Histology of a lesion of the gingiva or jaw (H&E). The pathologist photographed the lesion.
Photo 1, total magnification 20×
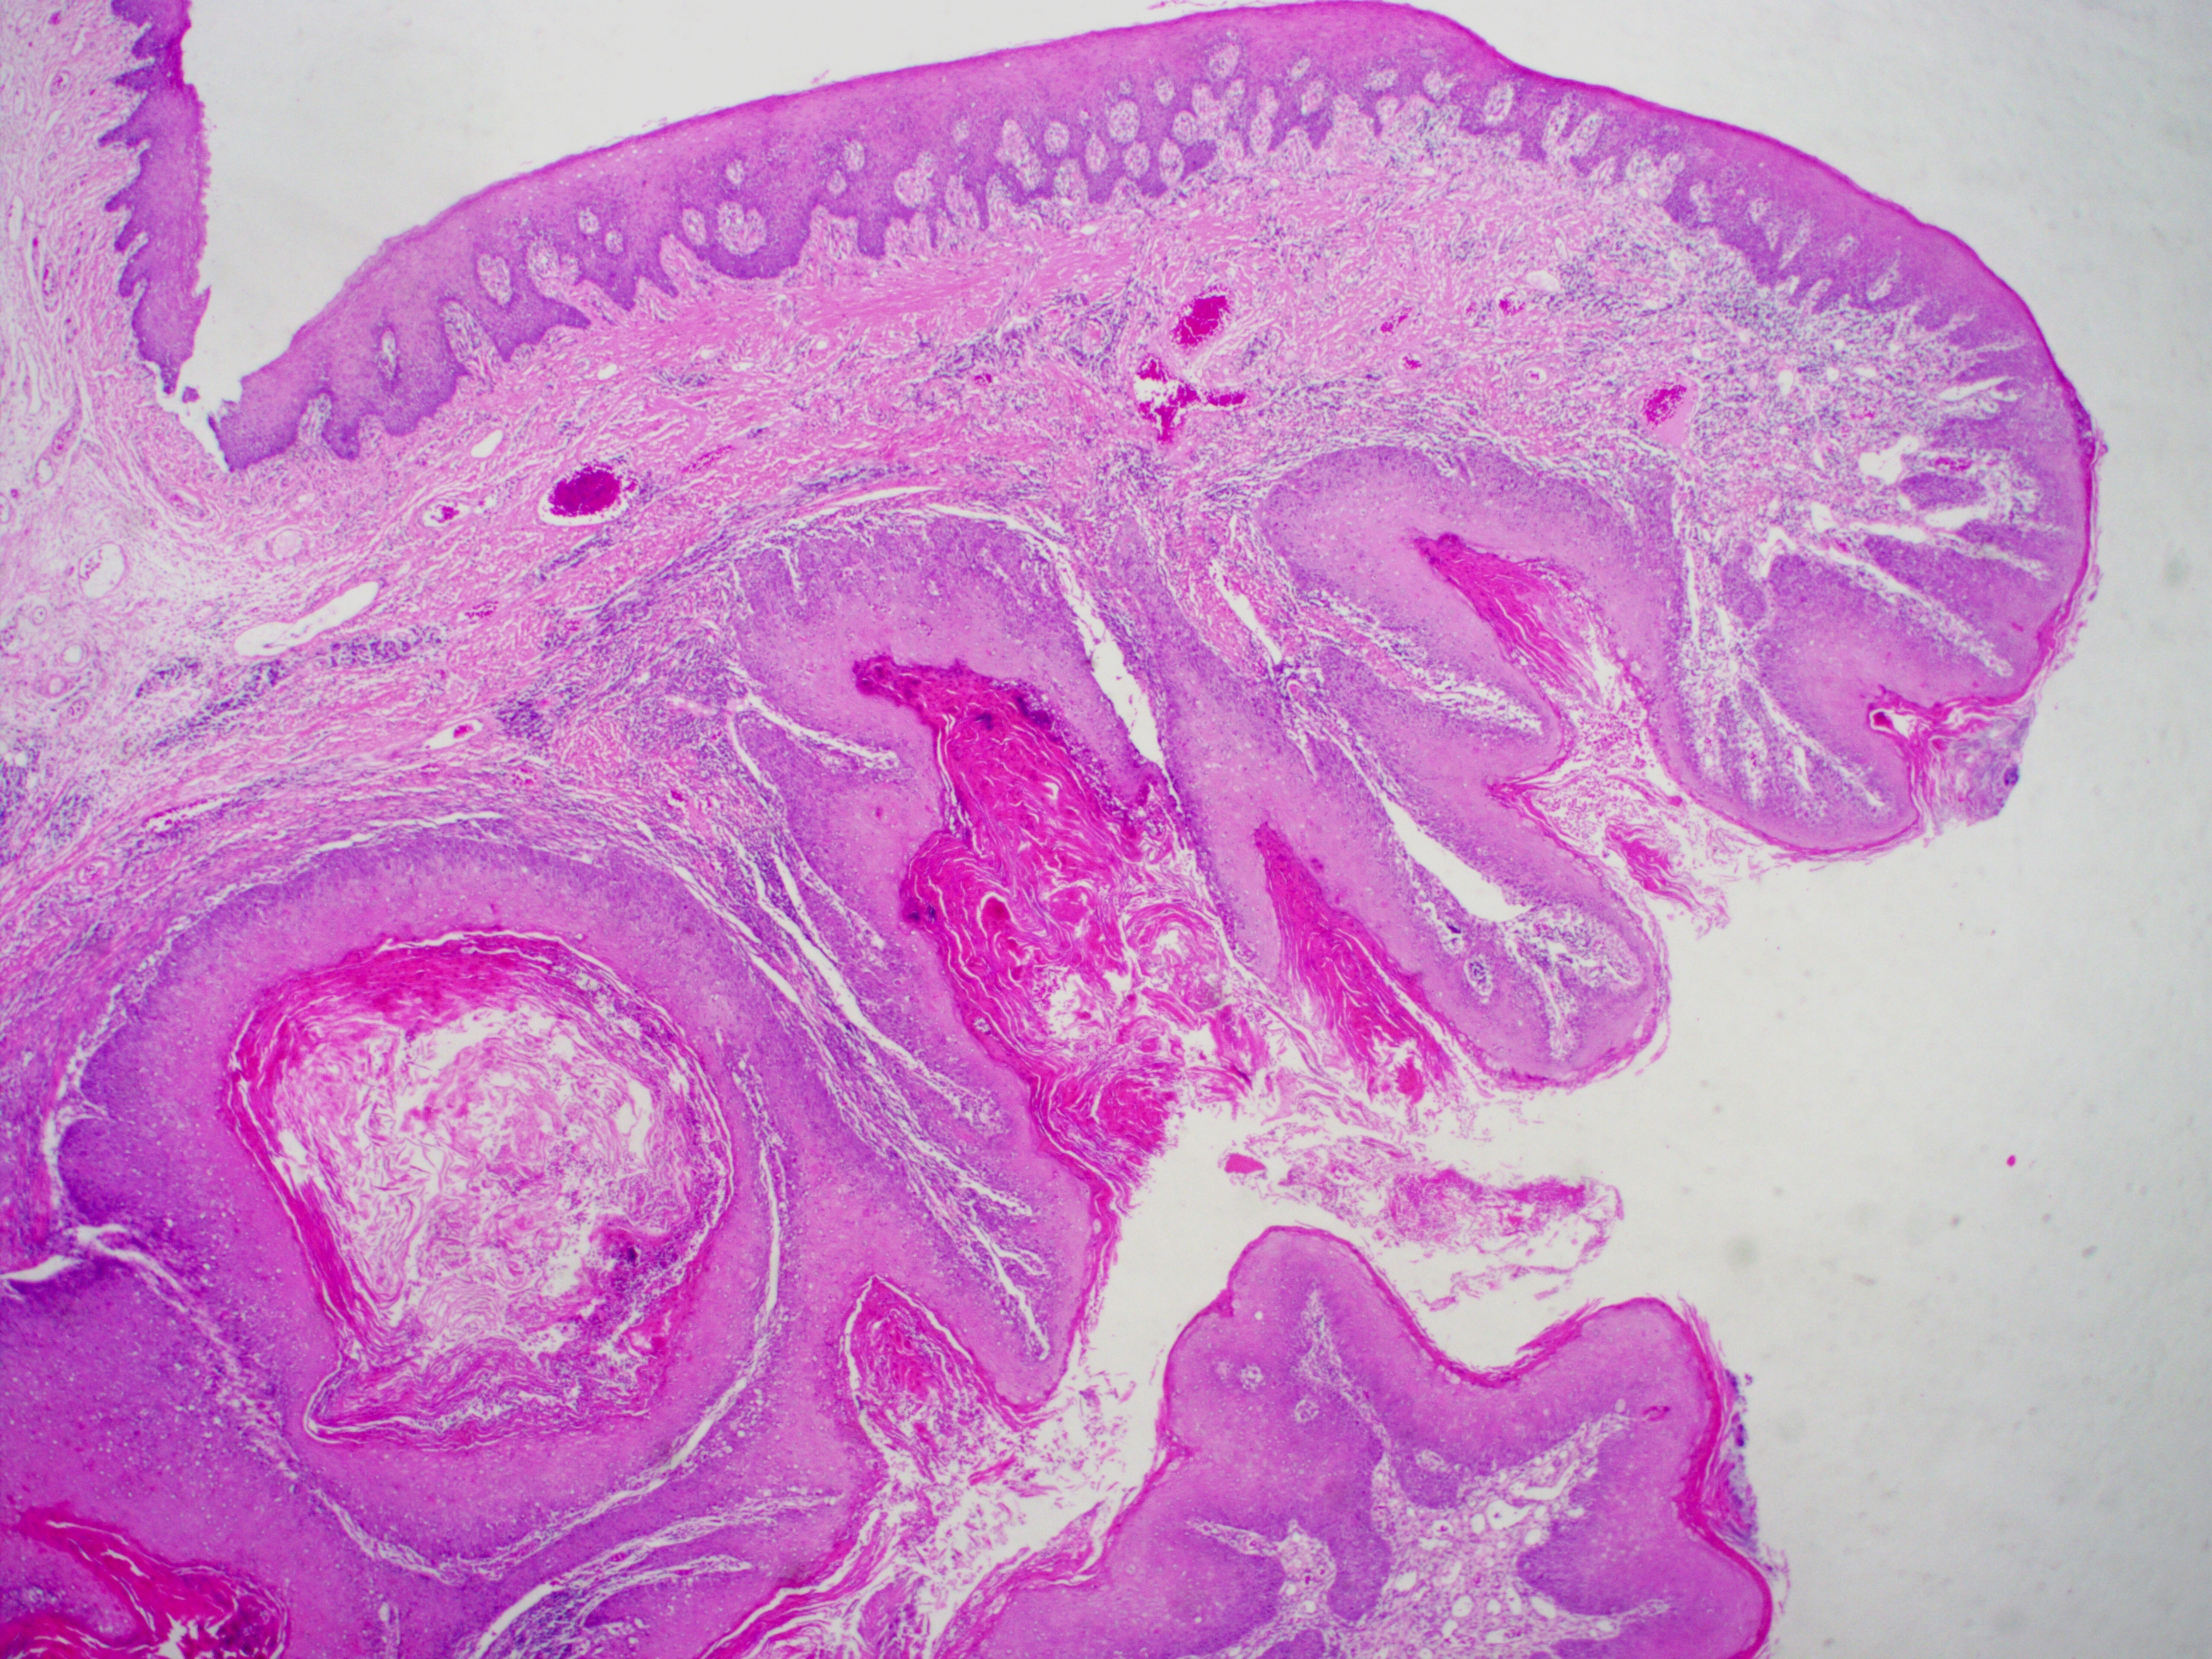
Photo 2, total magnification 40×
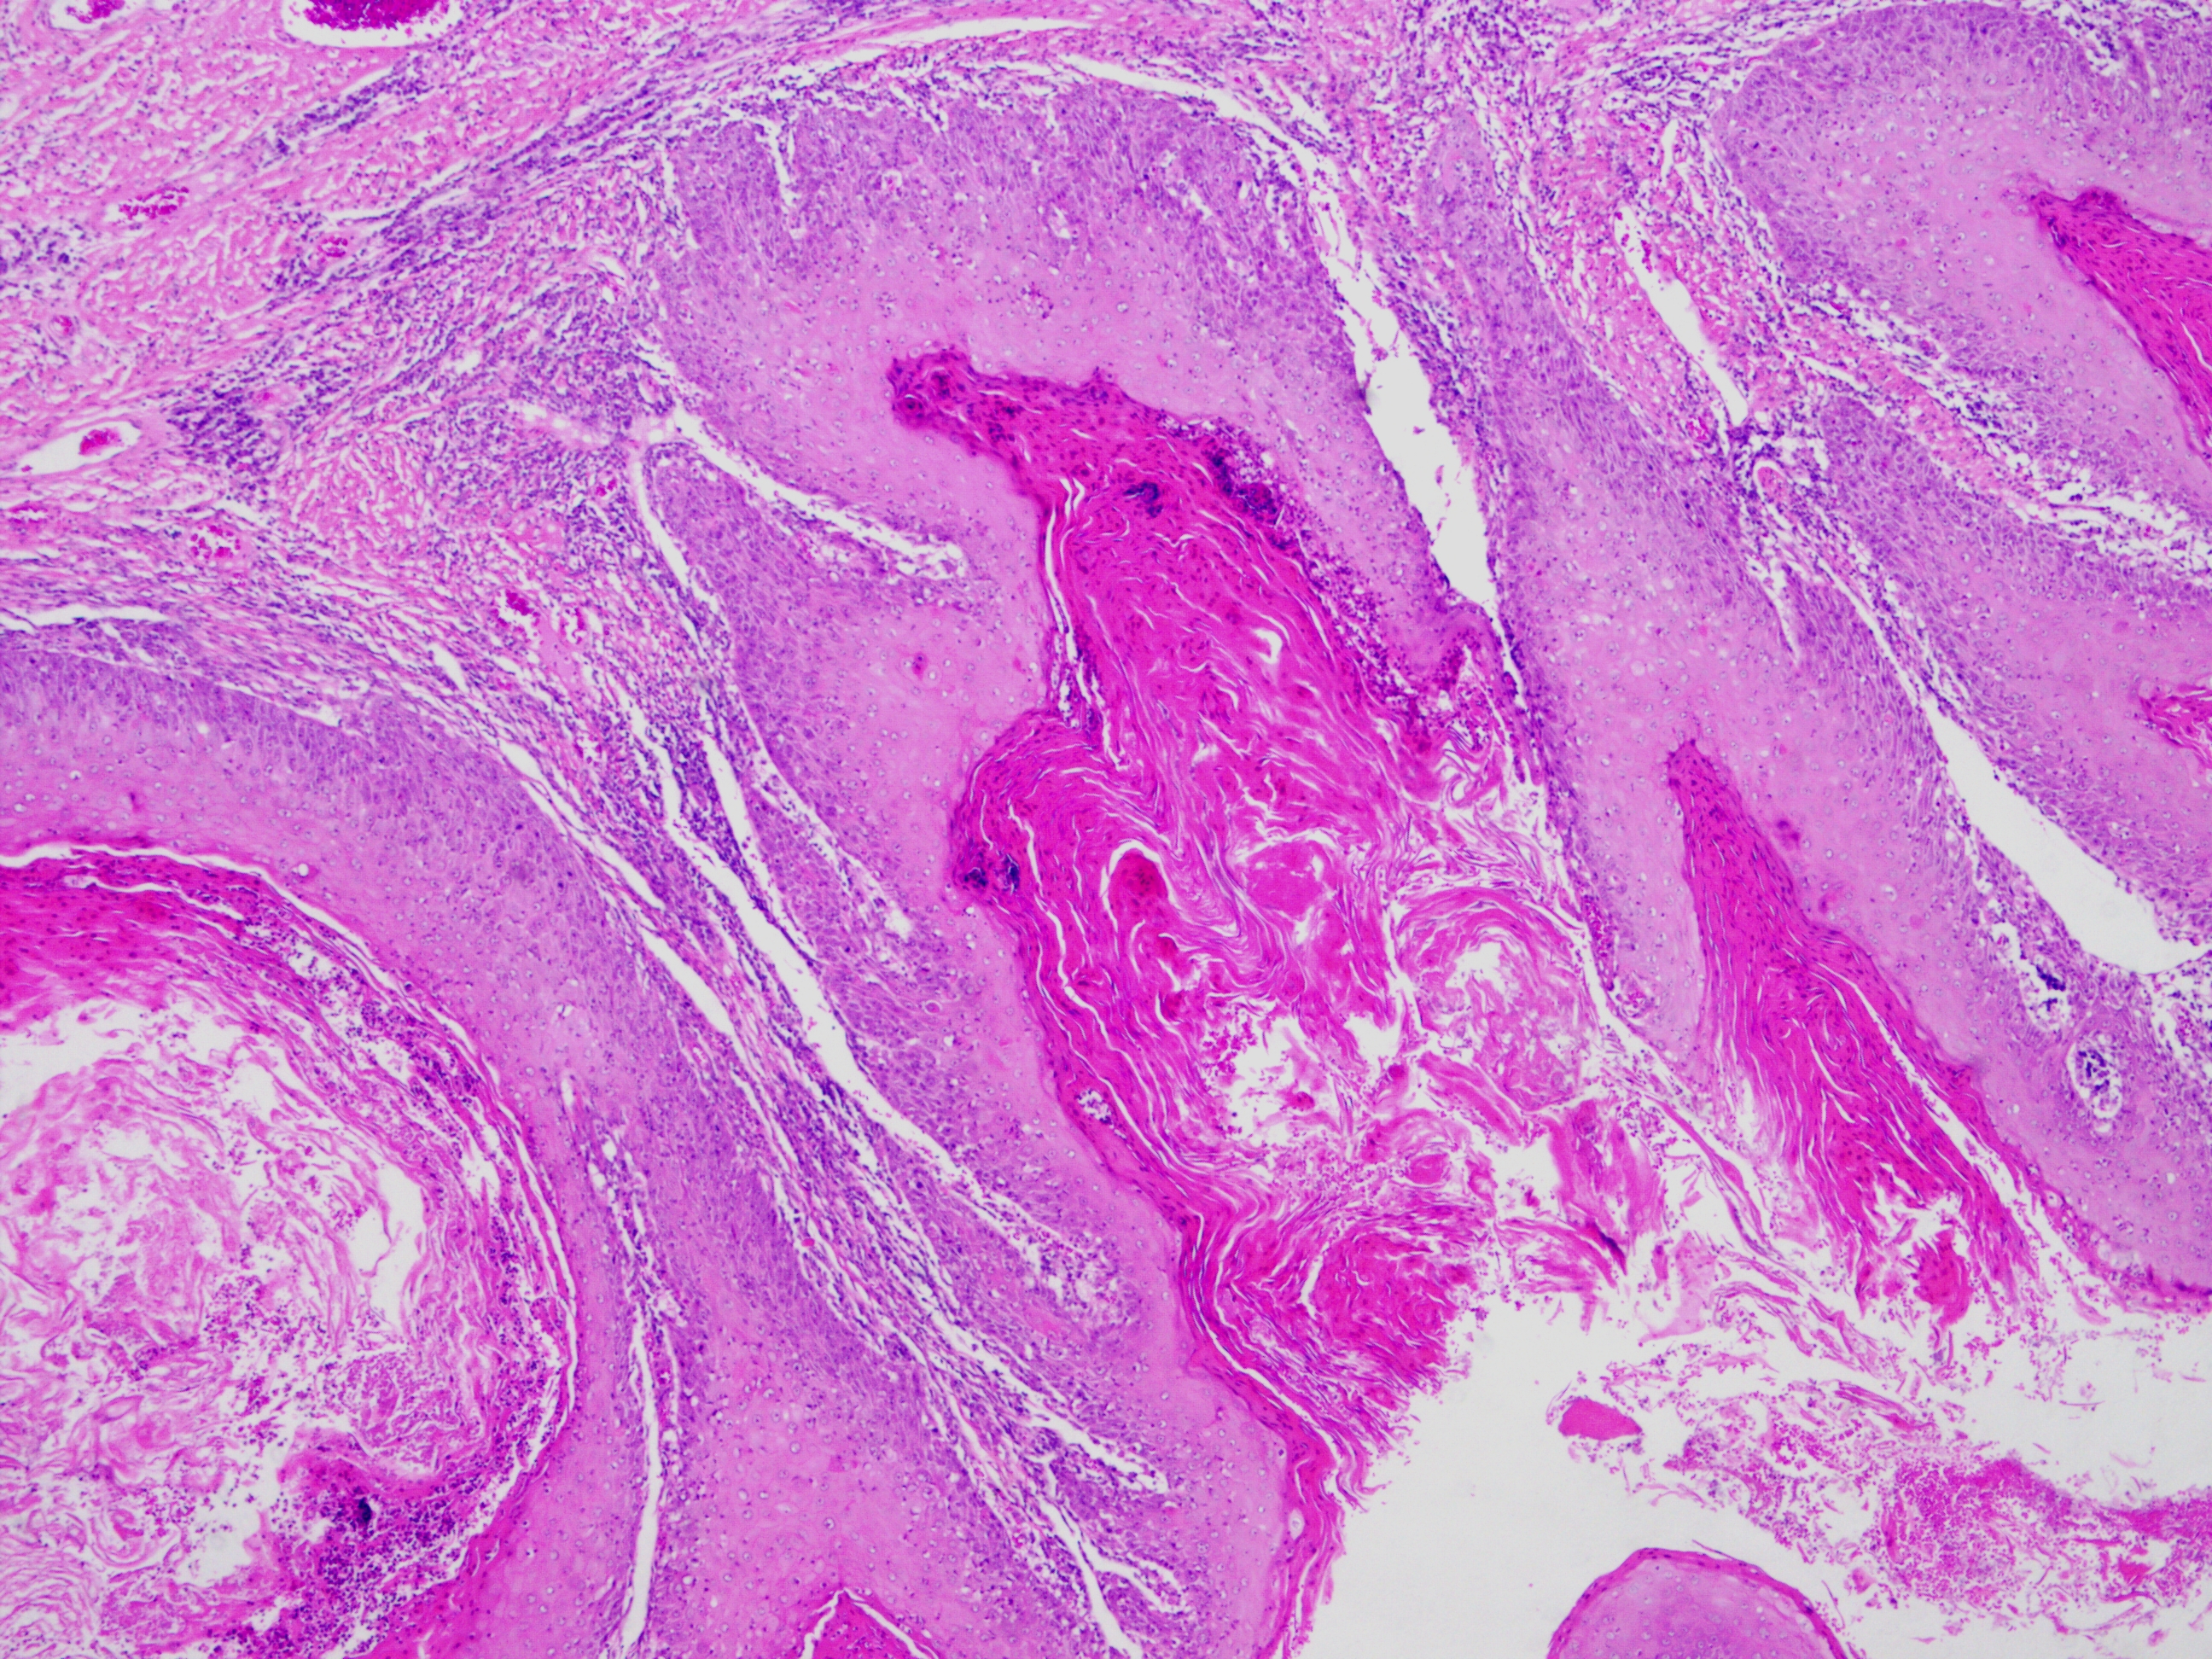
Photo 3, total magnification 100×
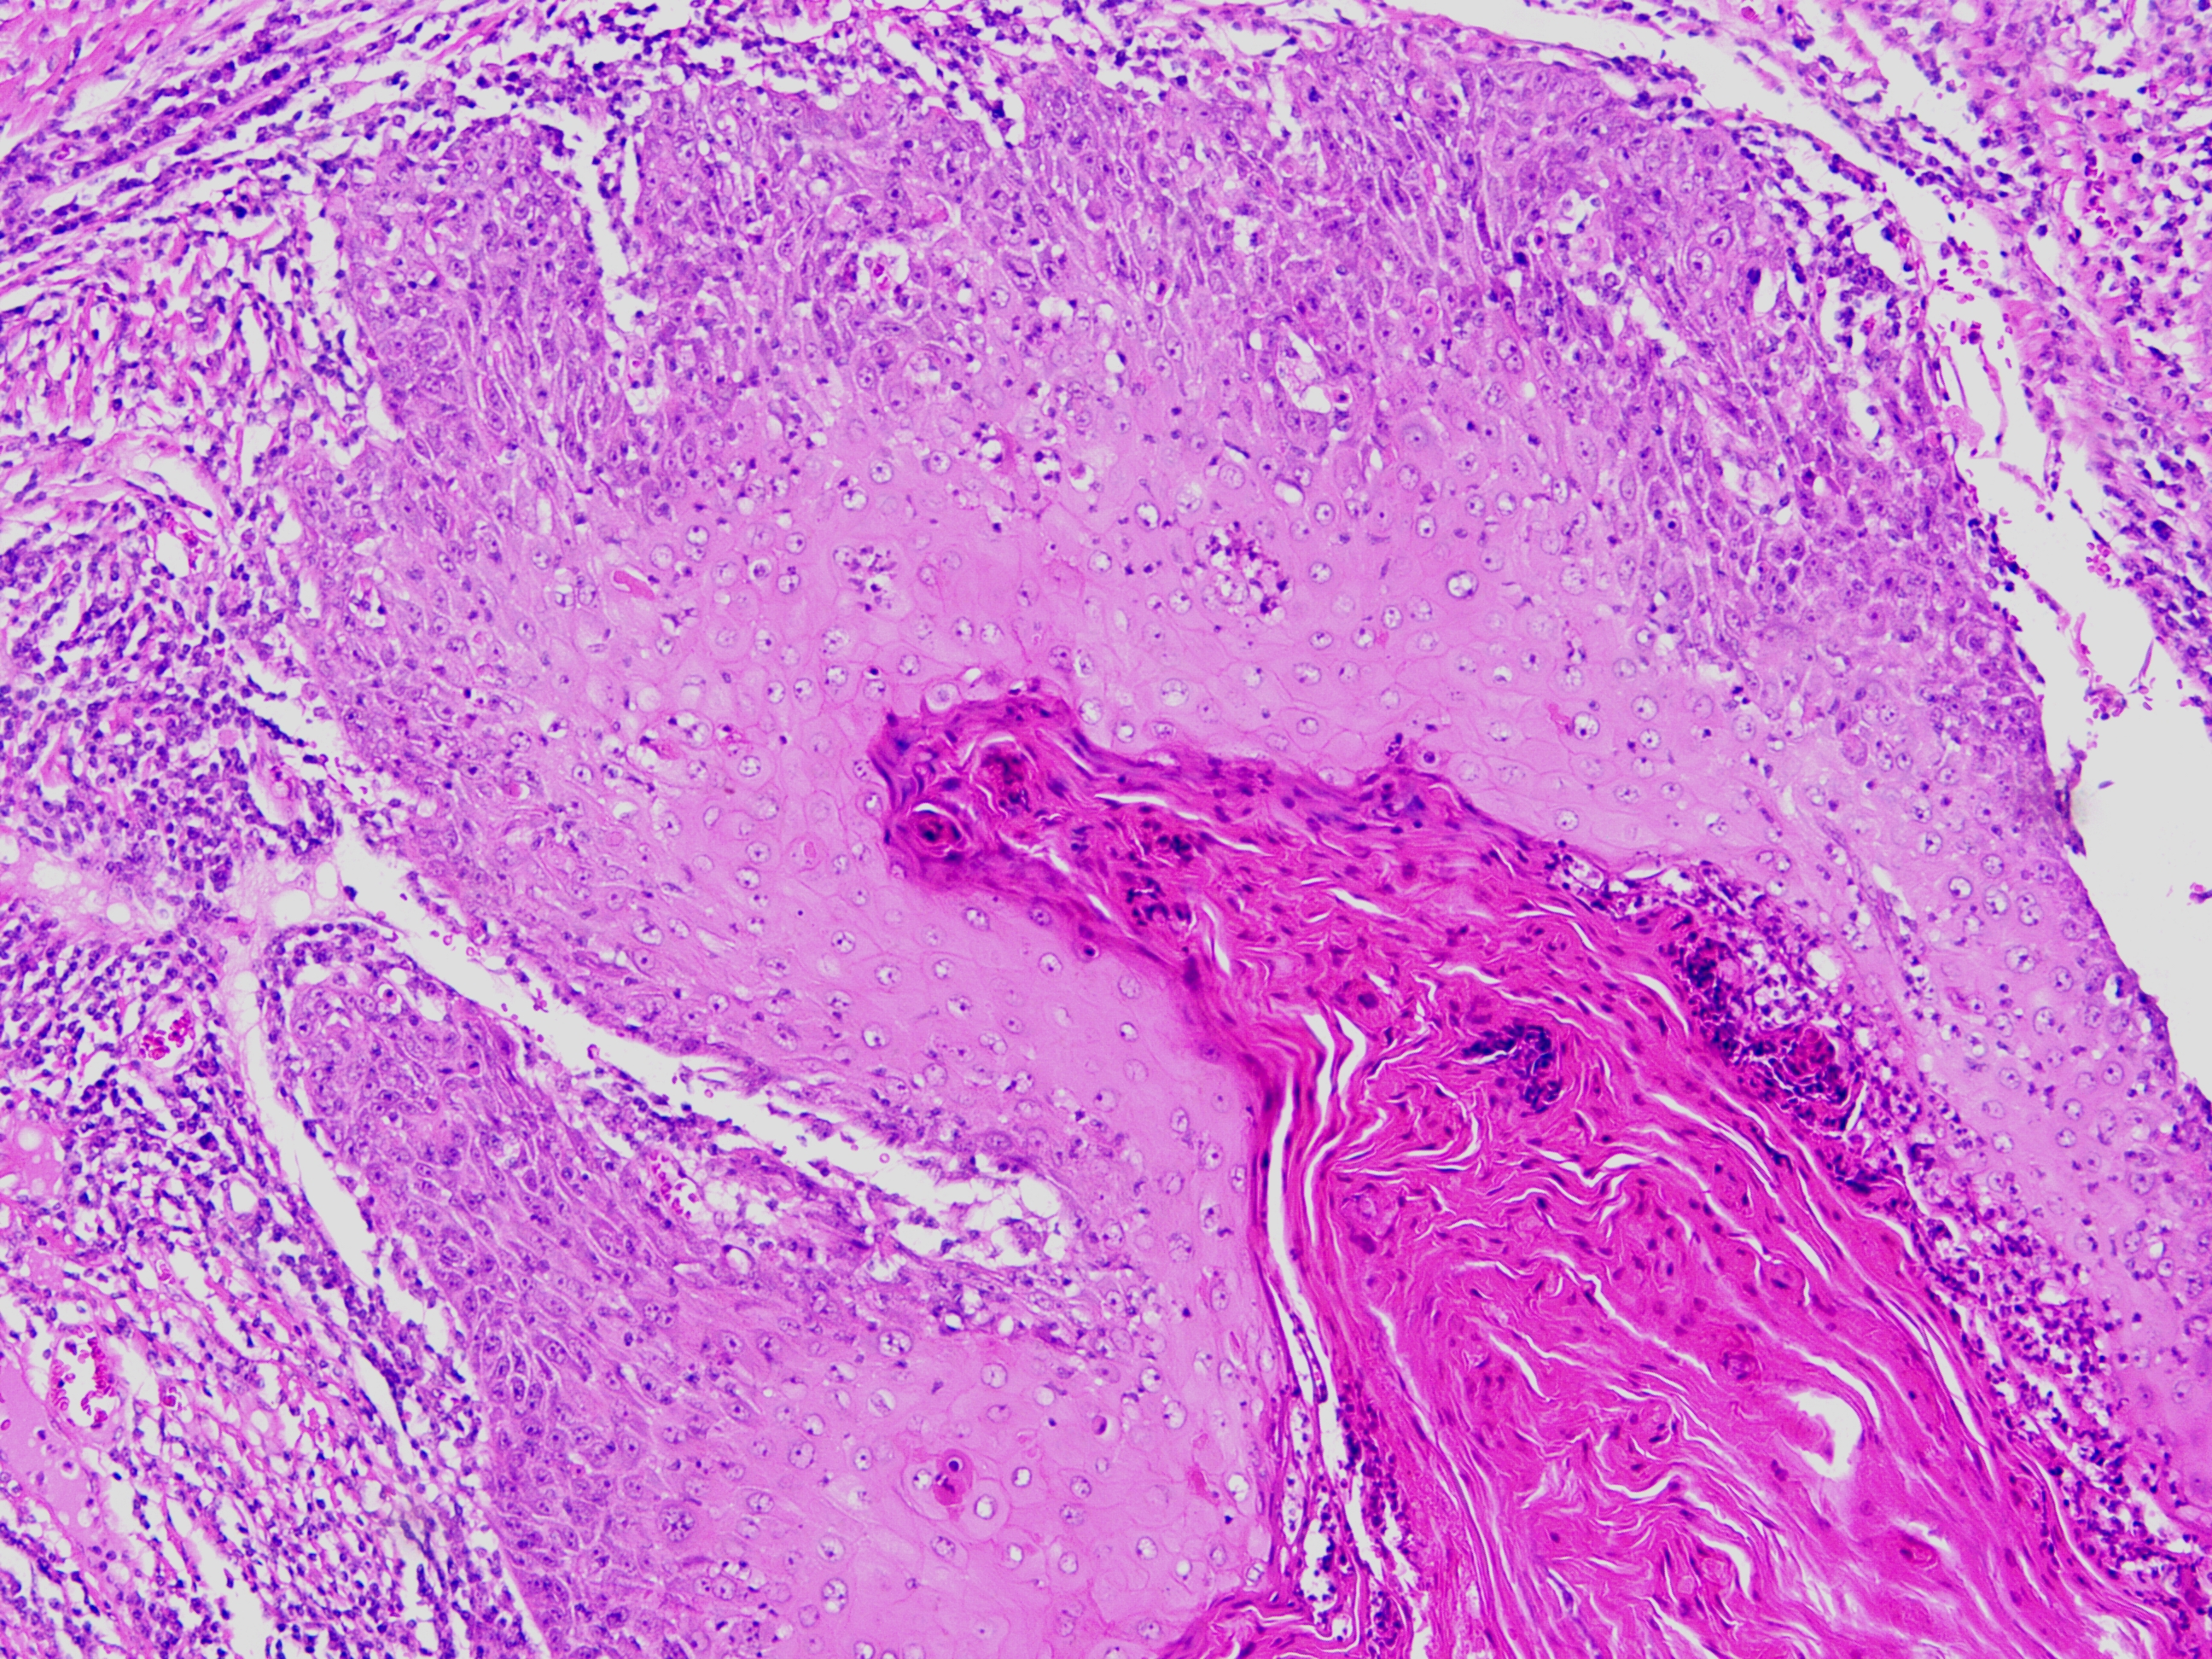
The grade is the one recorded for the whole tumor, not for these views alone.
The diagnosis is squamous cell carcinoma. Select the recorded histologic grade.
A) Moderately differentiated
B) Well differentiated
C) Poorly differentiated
Well differentiated (option B).